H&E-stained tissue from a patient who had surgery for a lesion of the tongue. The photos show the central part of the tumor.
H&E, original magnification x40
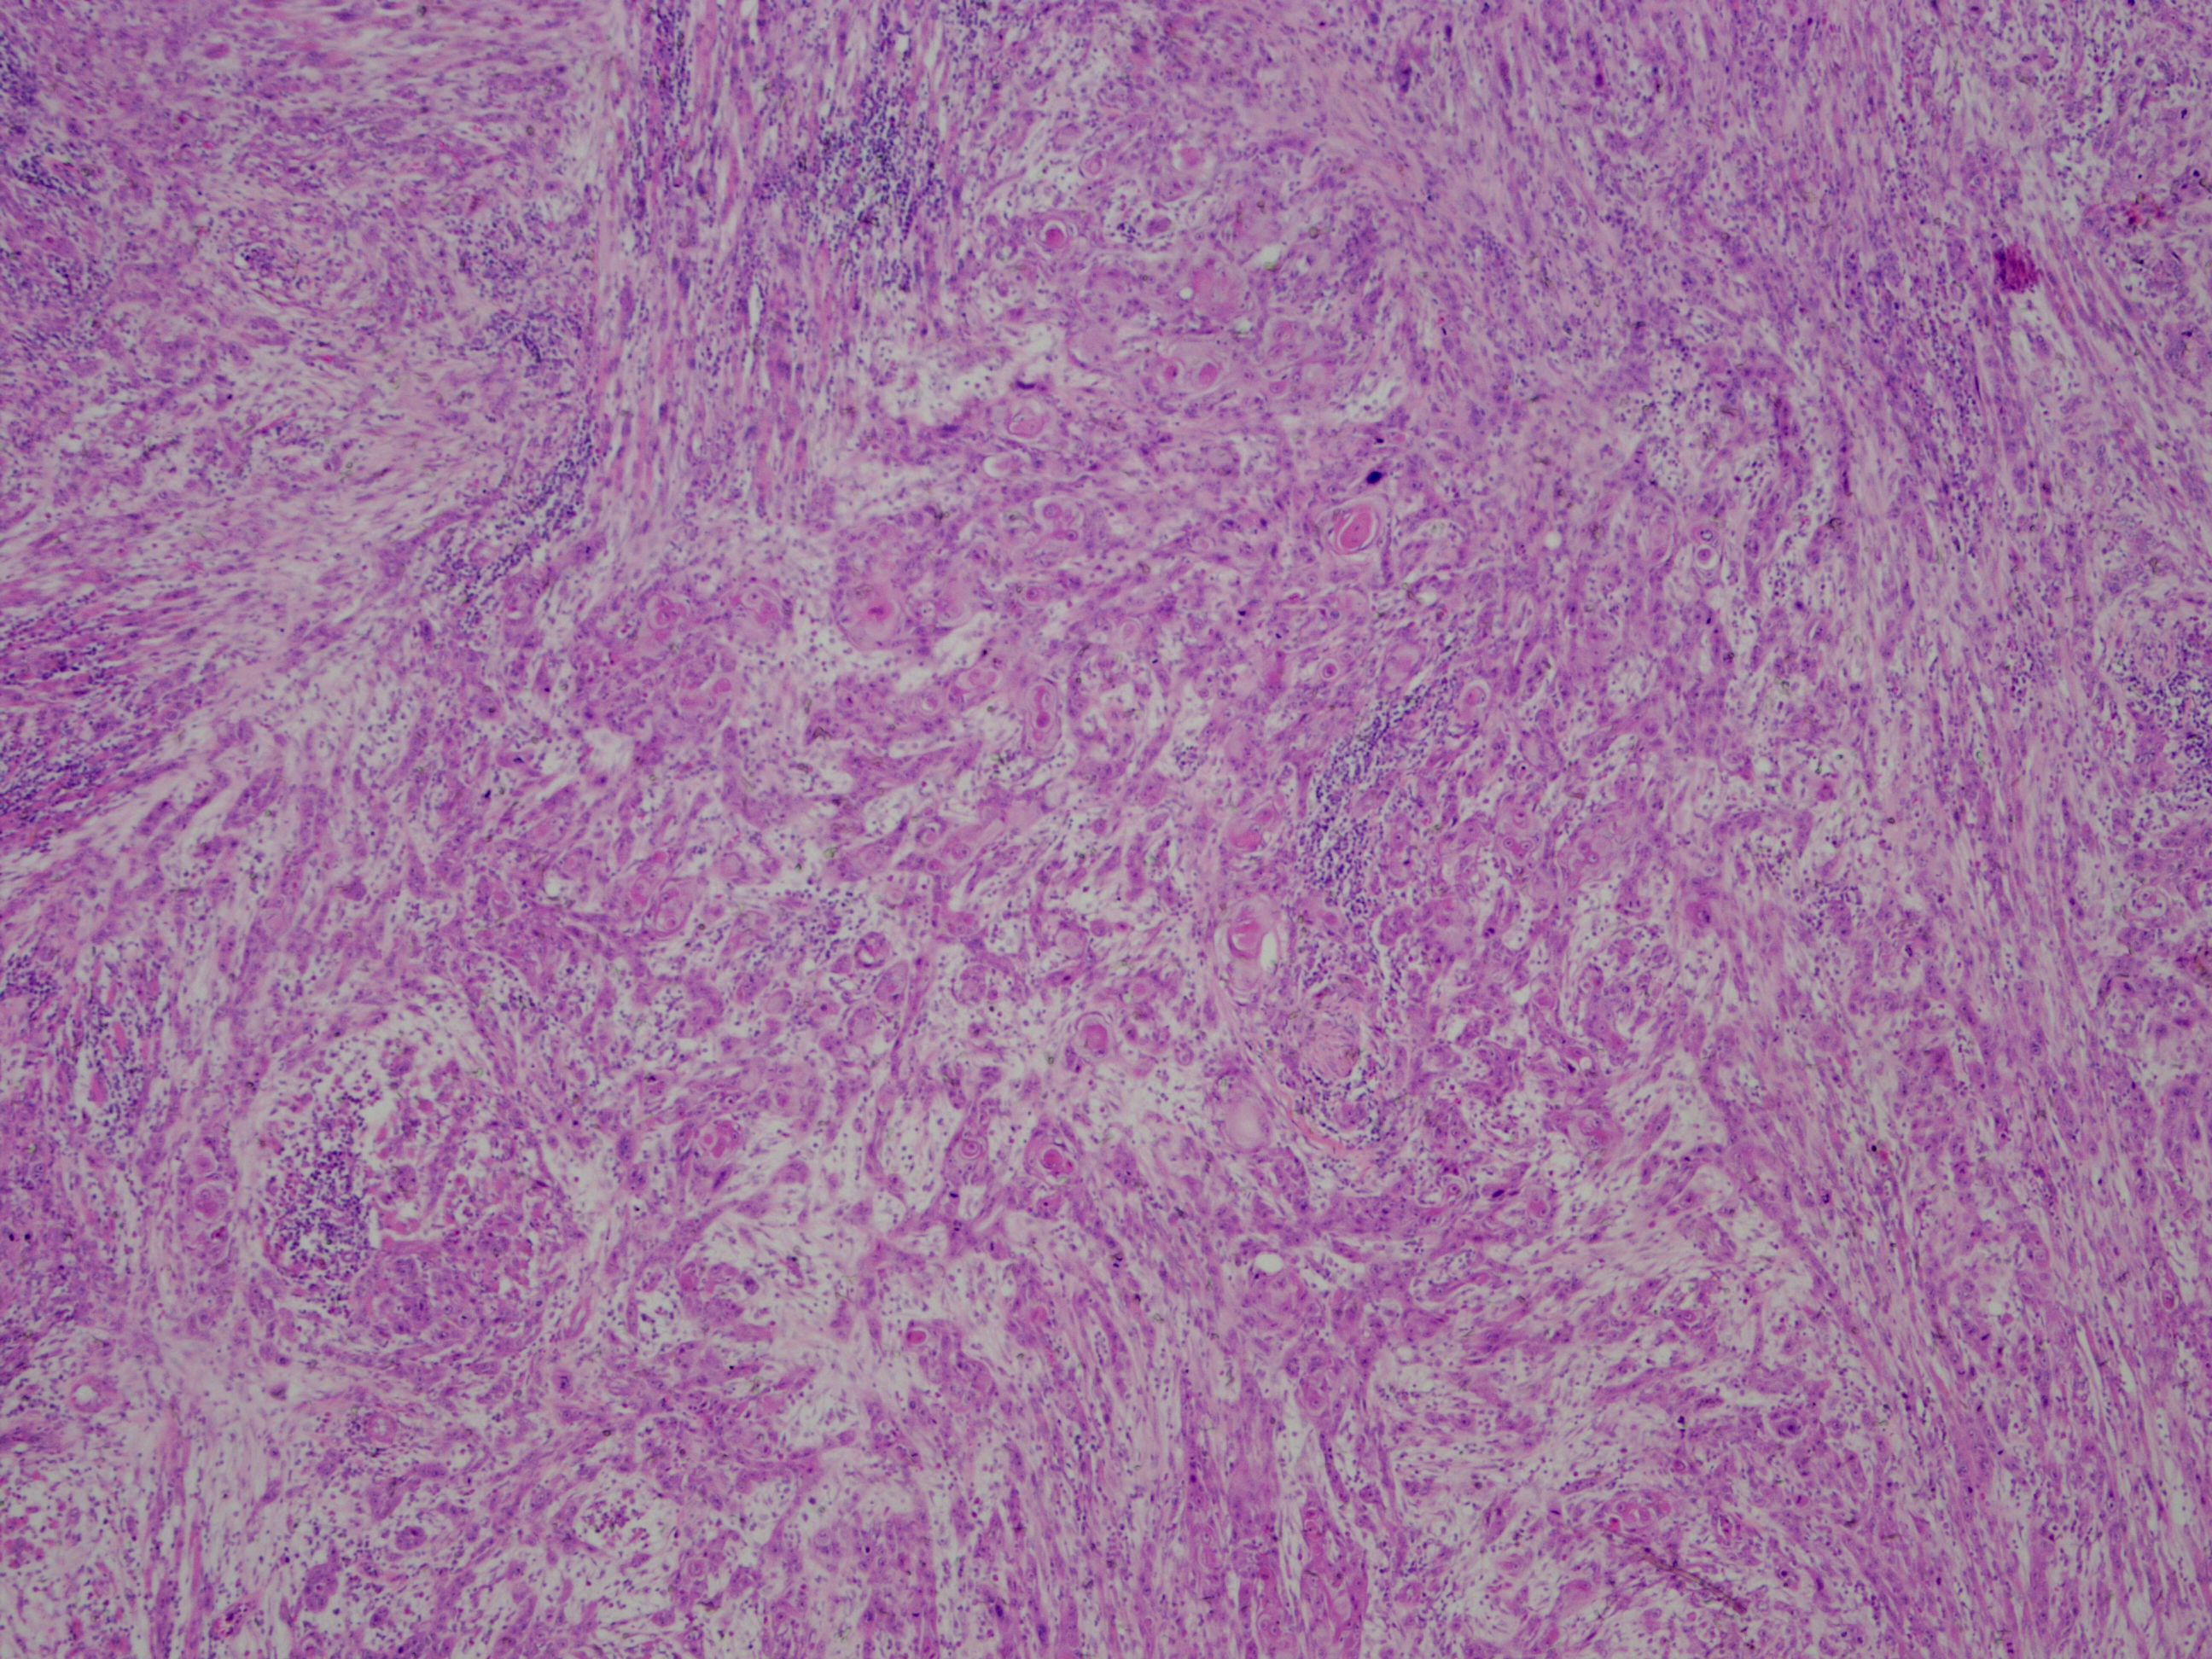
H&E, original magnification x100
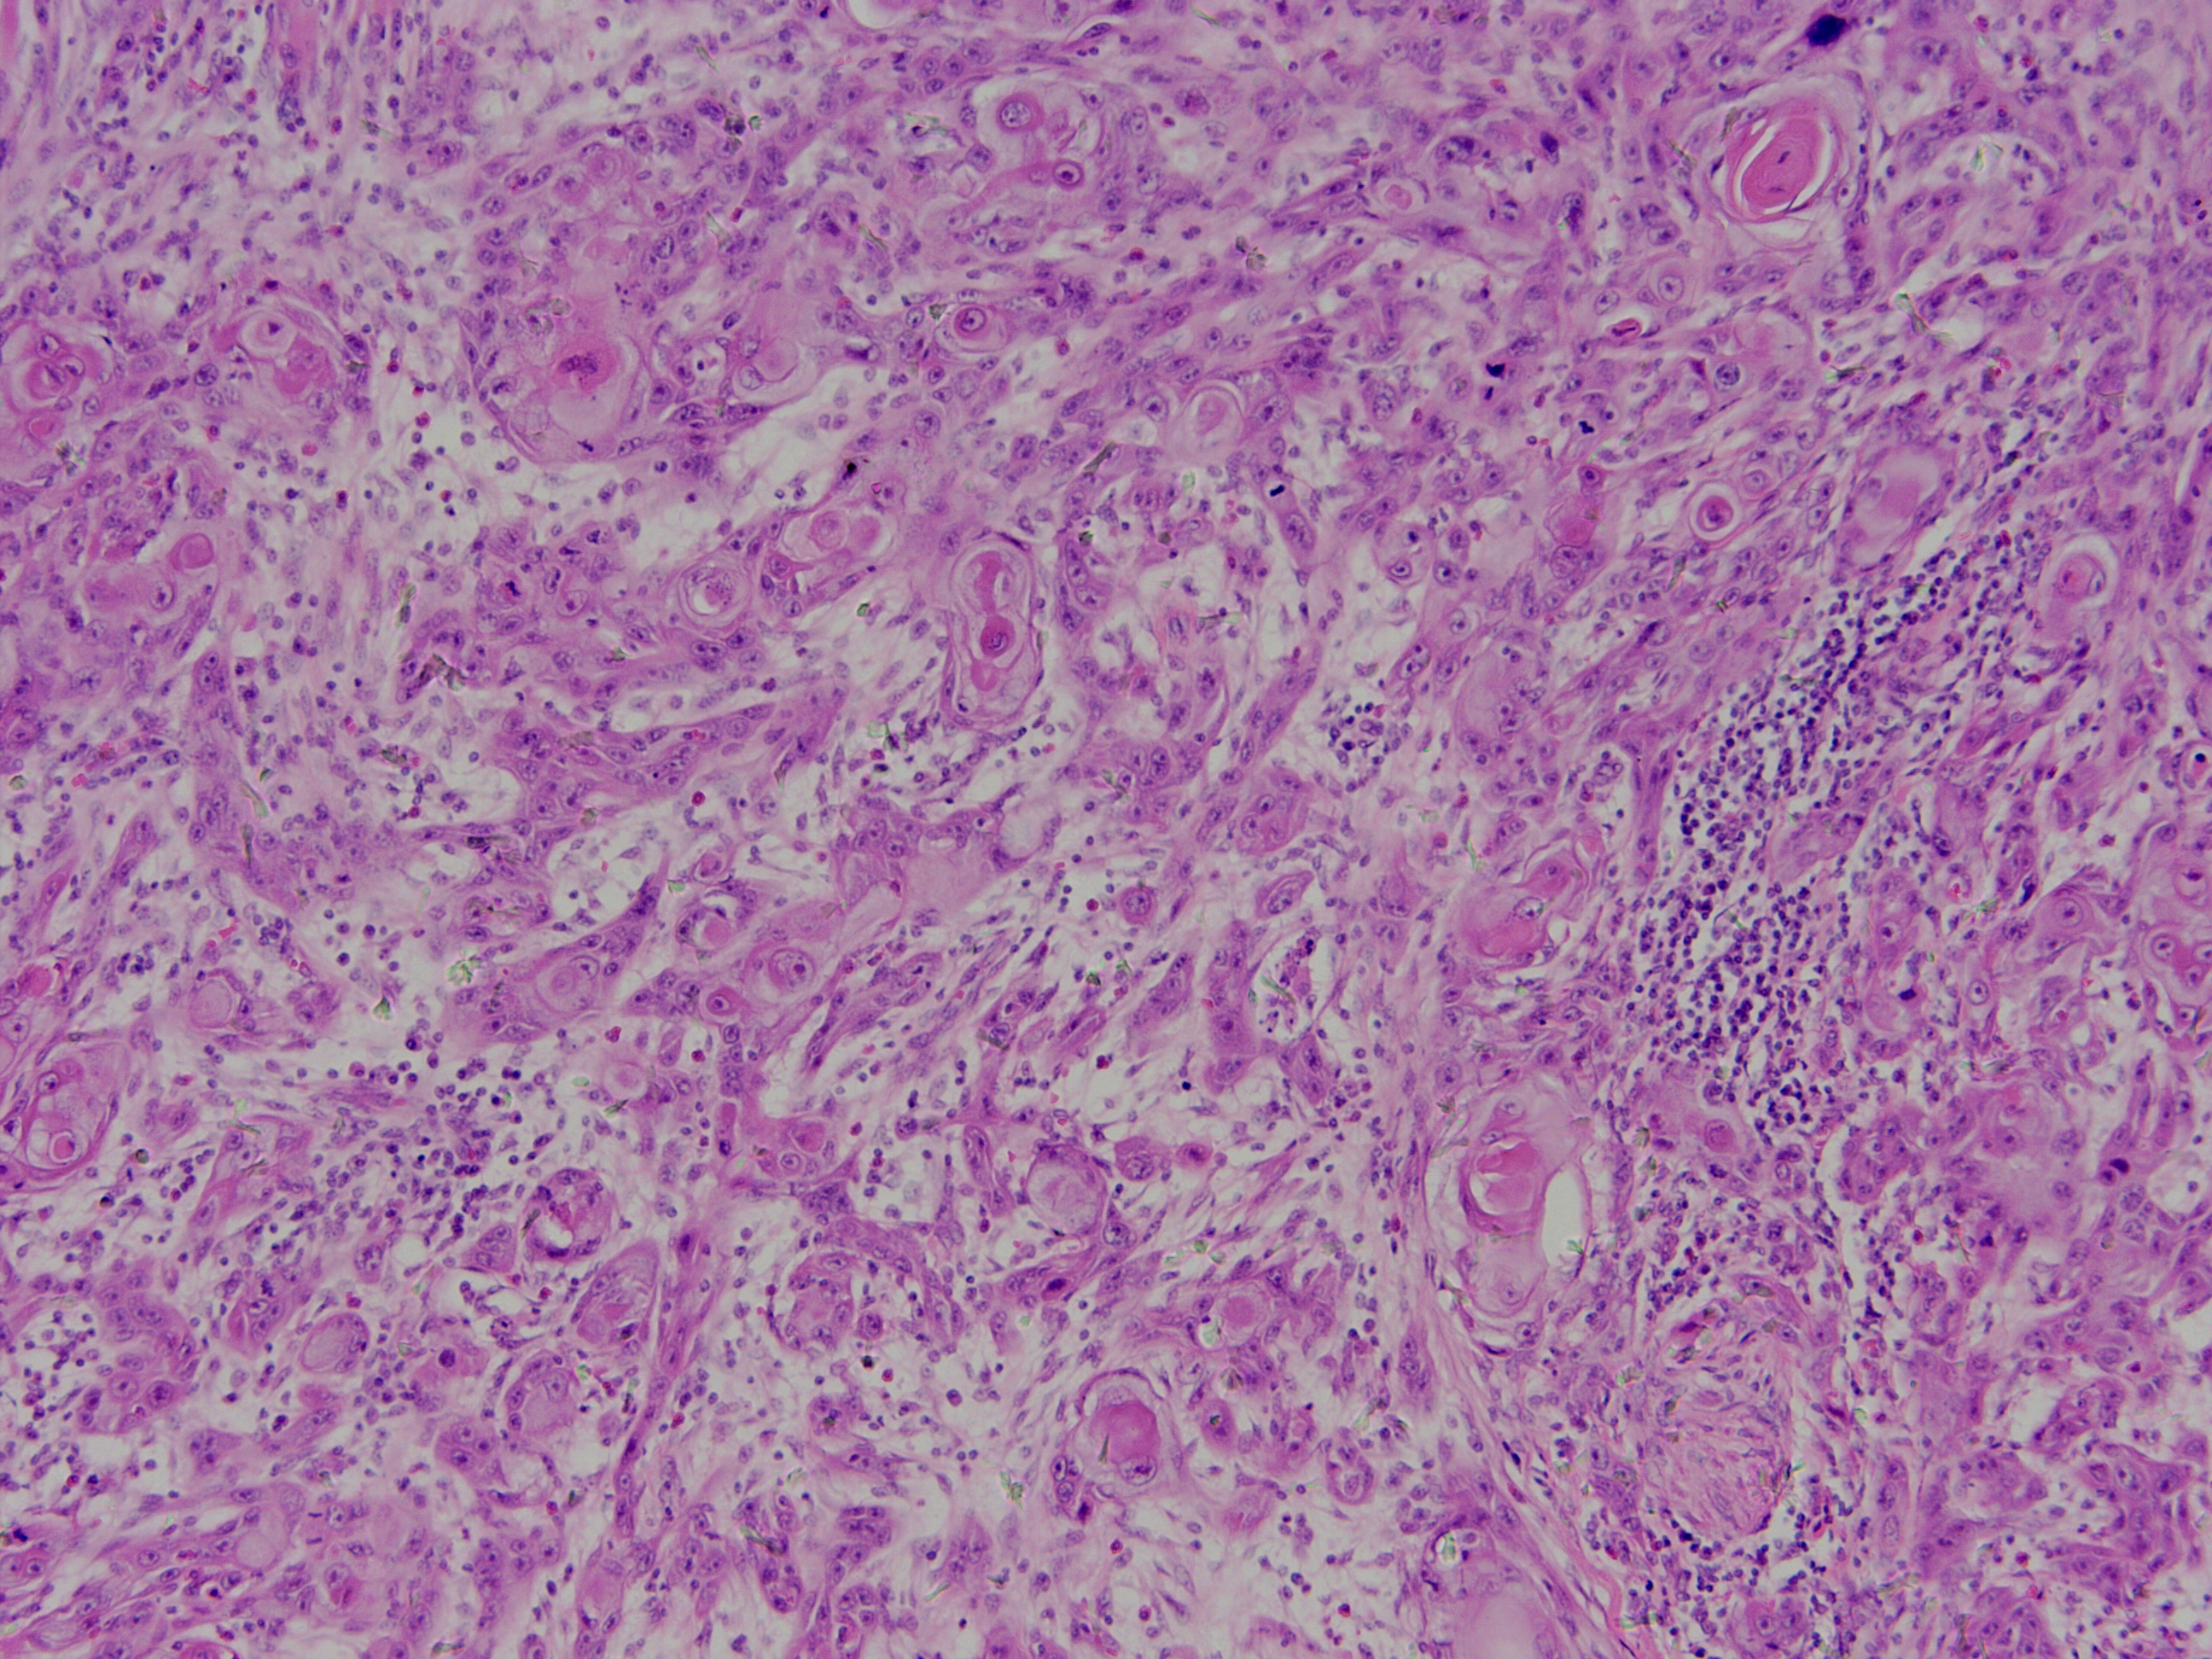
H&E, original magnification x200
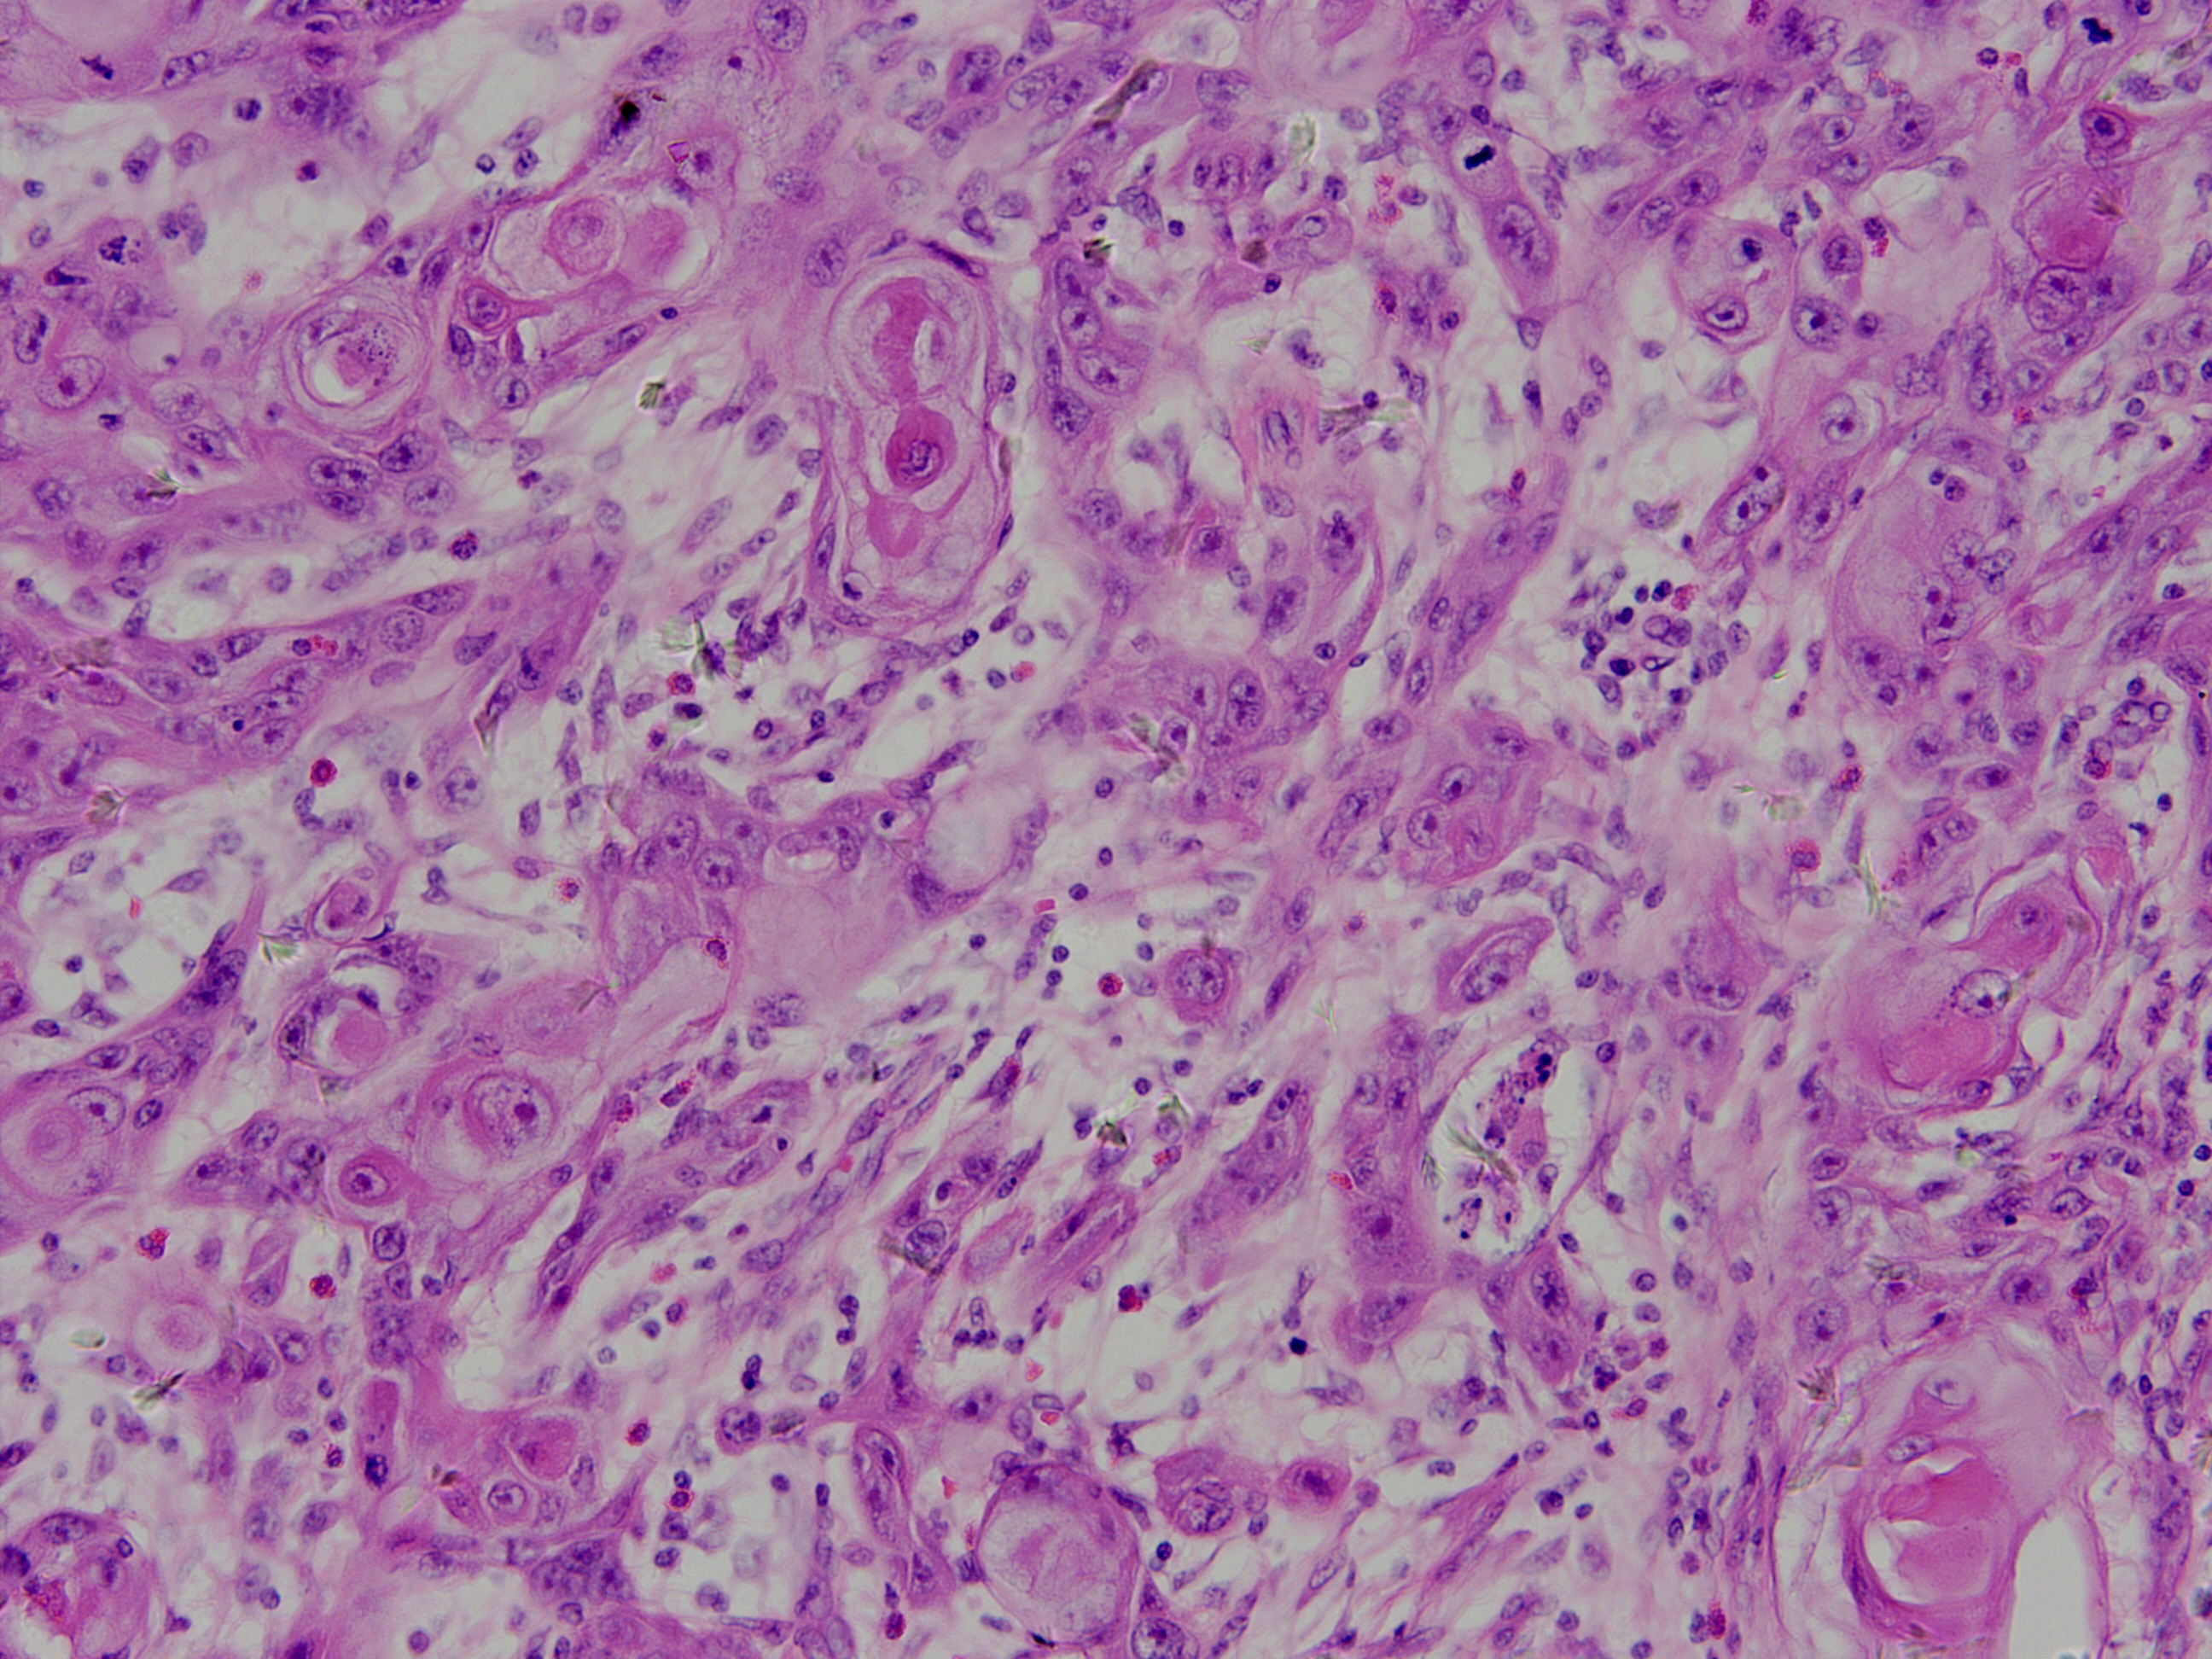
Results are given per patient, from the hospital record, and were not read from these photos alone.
Diagnosis: squamous cell carcinoma
Histologic grade: poorly differentiated
Vascular invasion: not recorded
Perineural invasion: not recorded
Lymph node metastasis: not recorded
Resection margin: clear of tumor